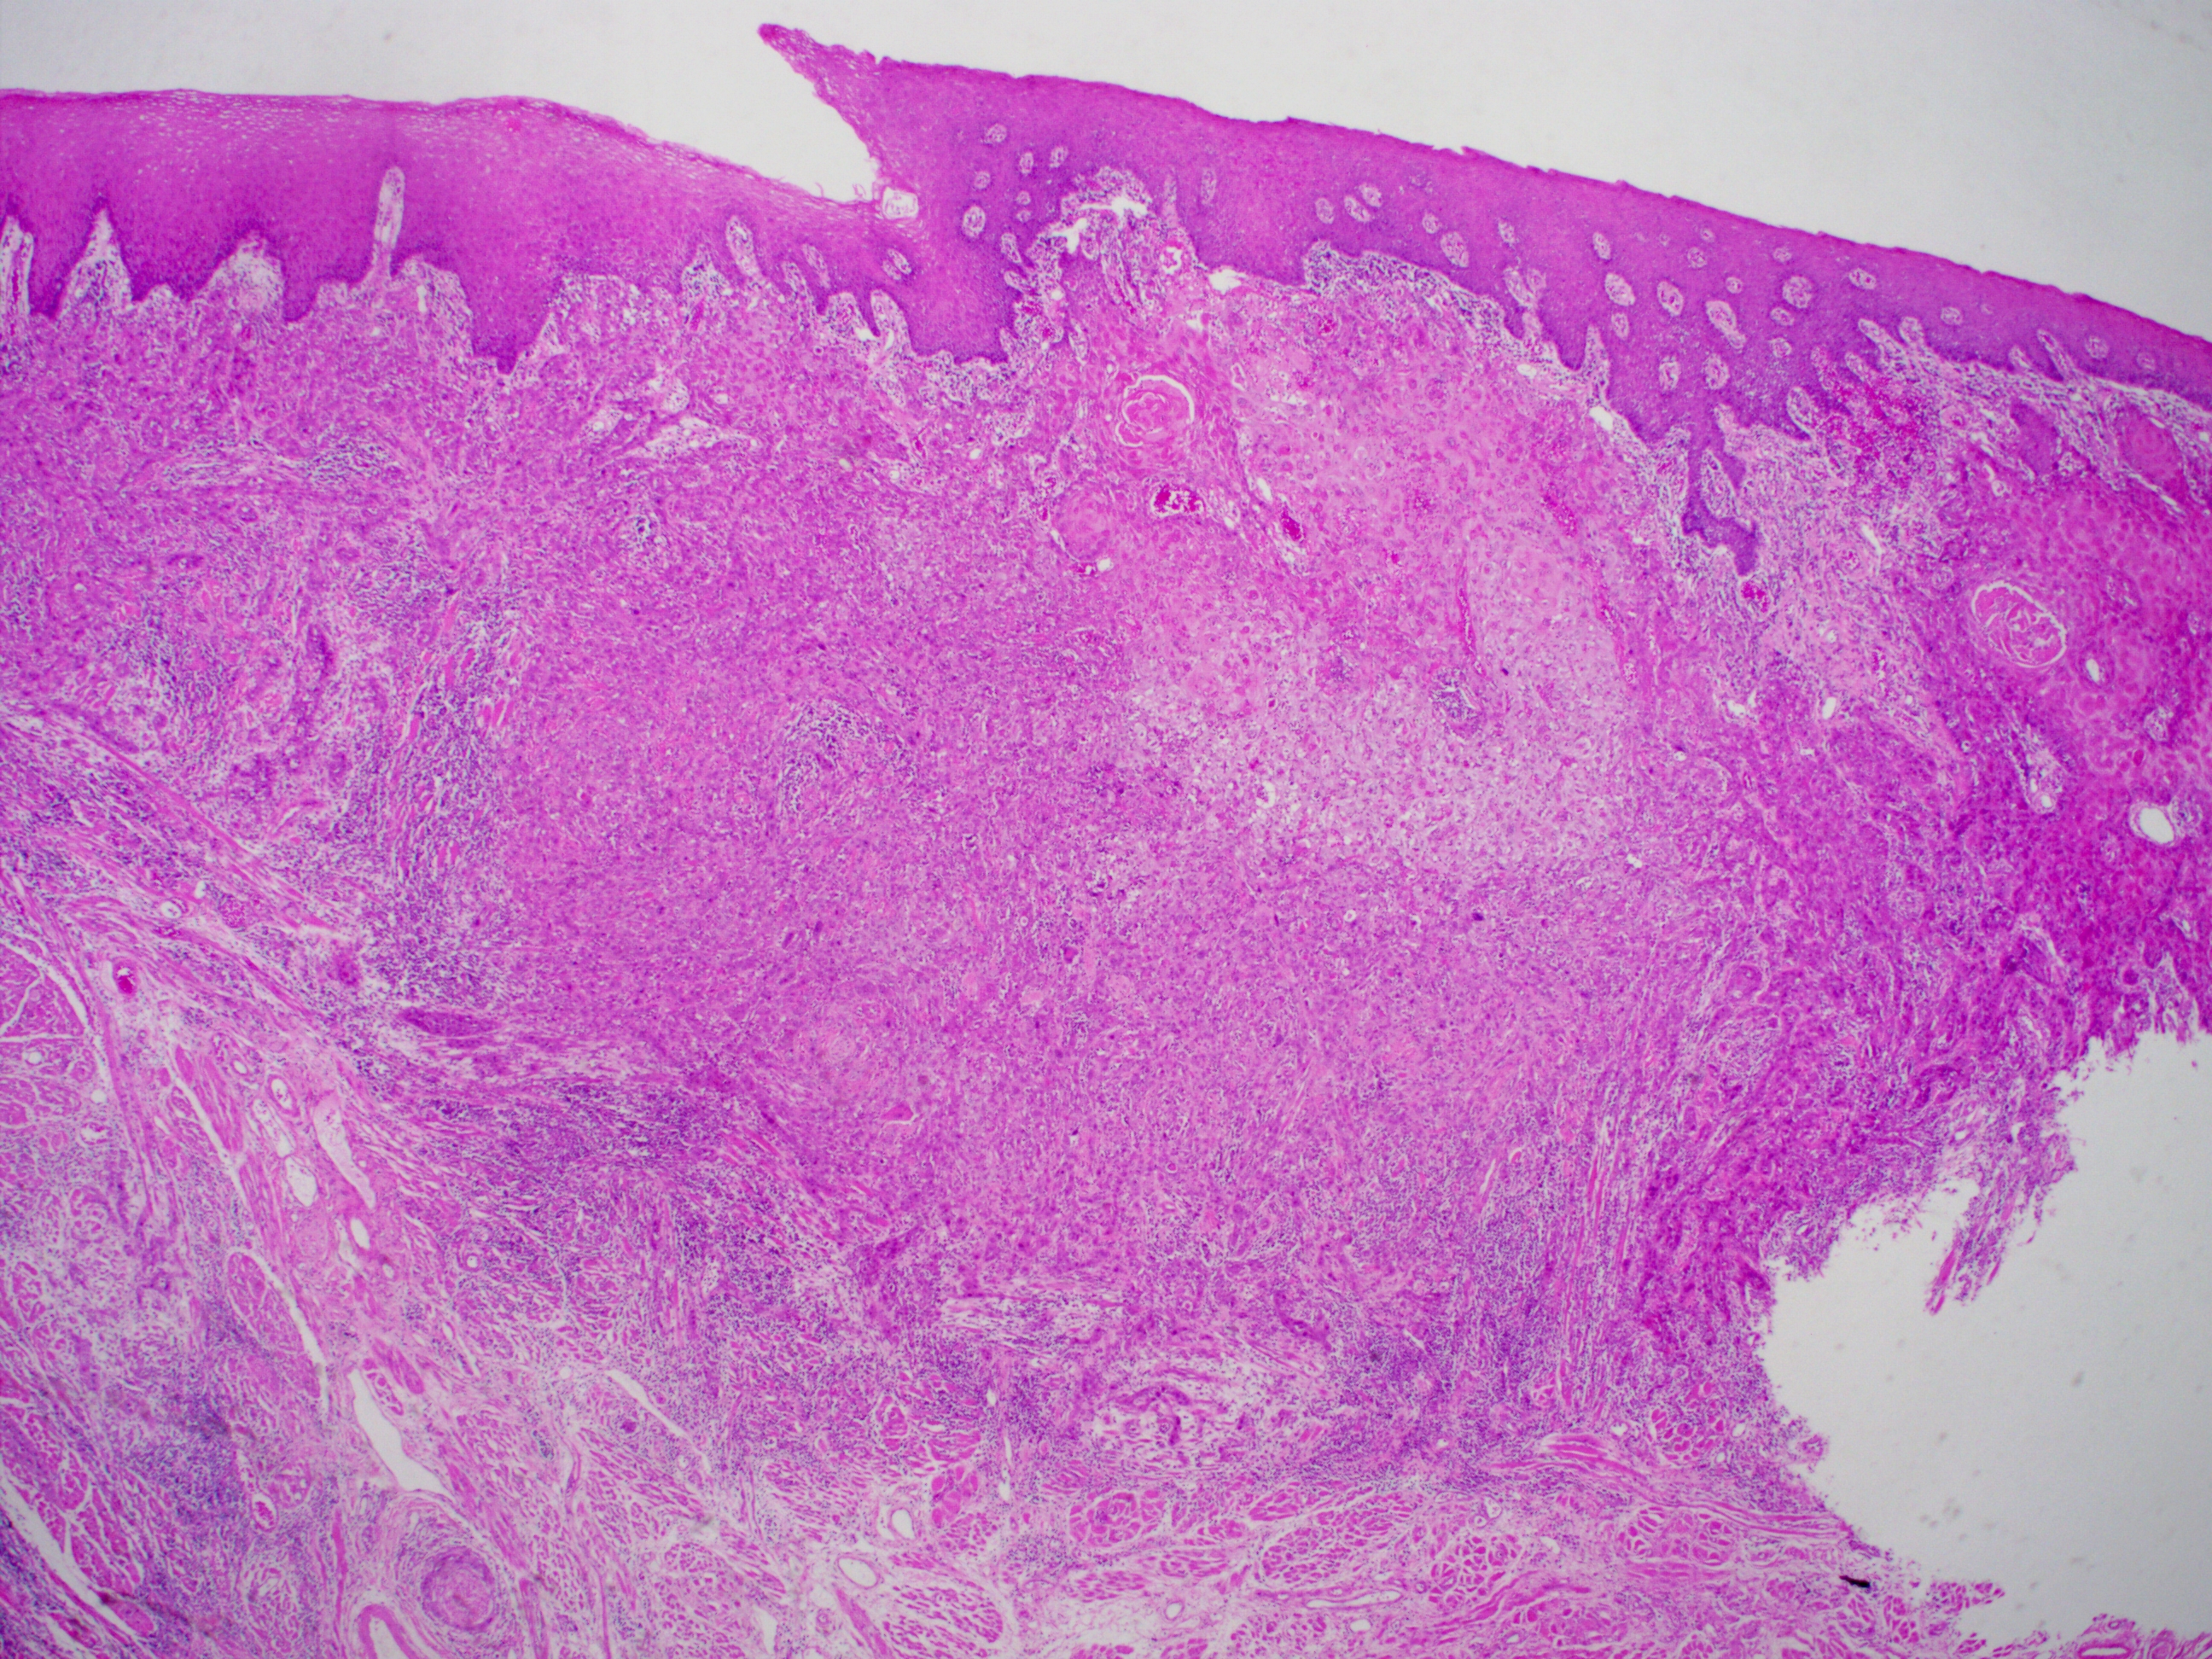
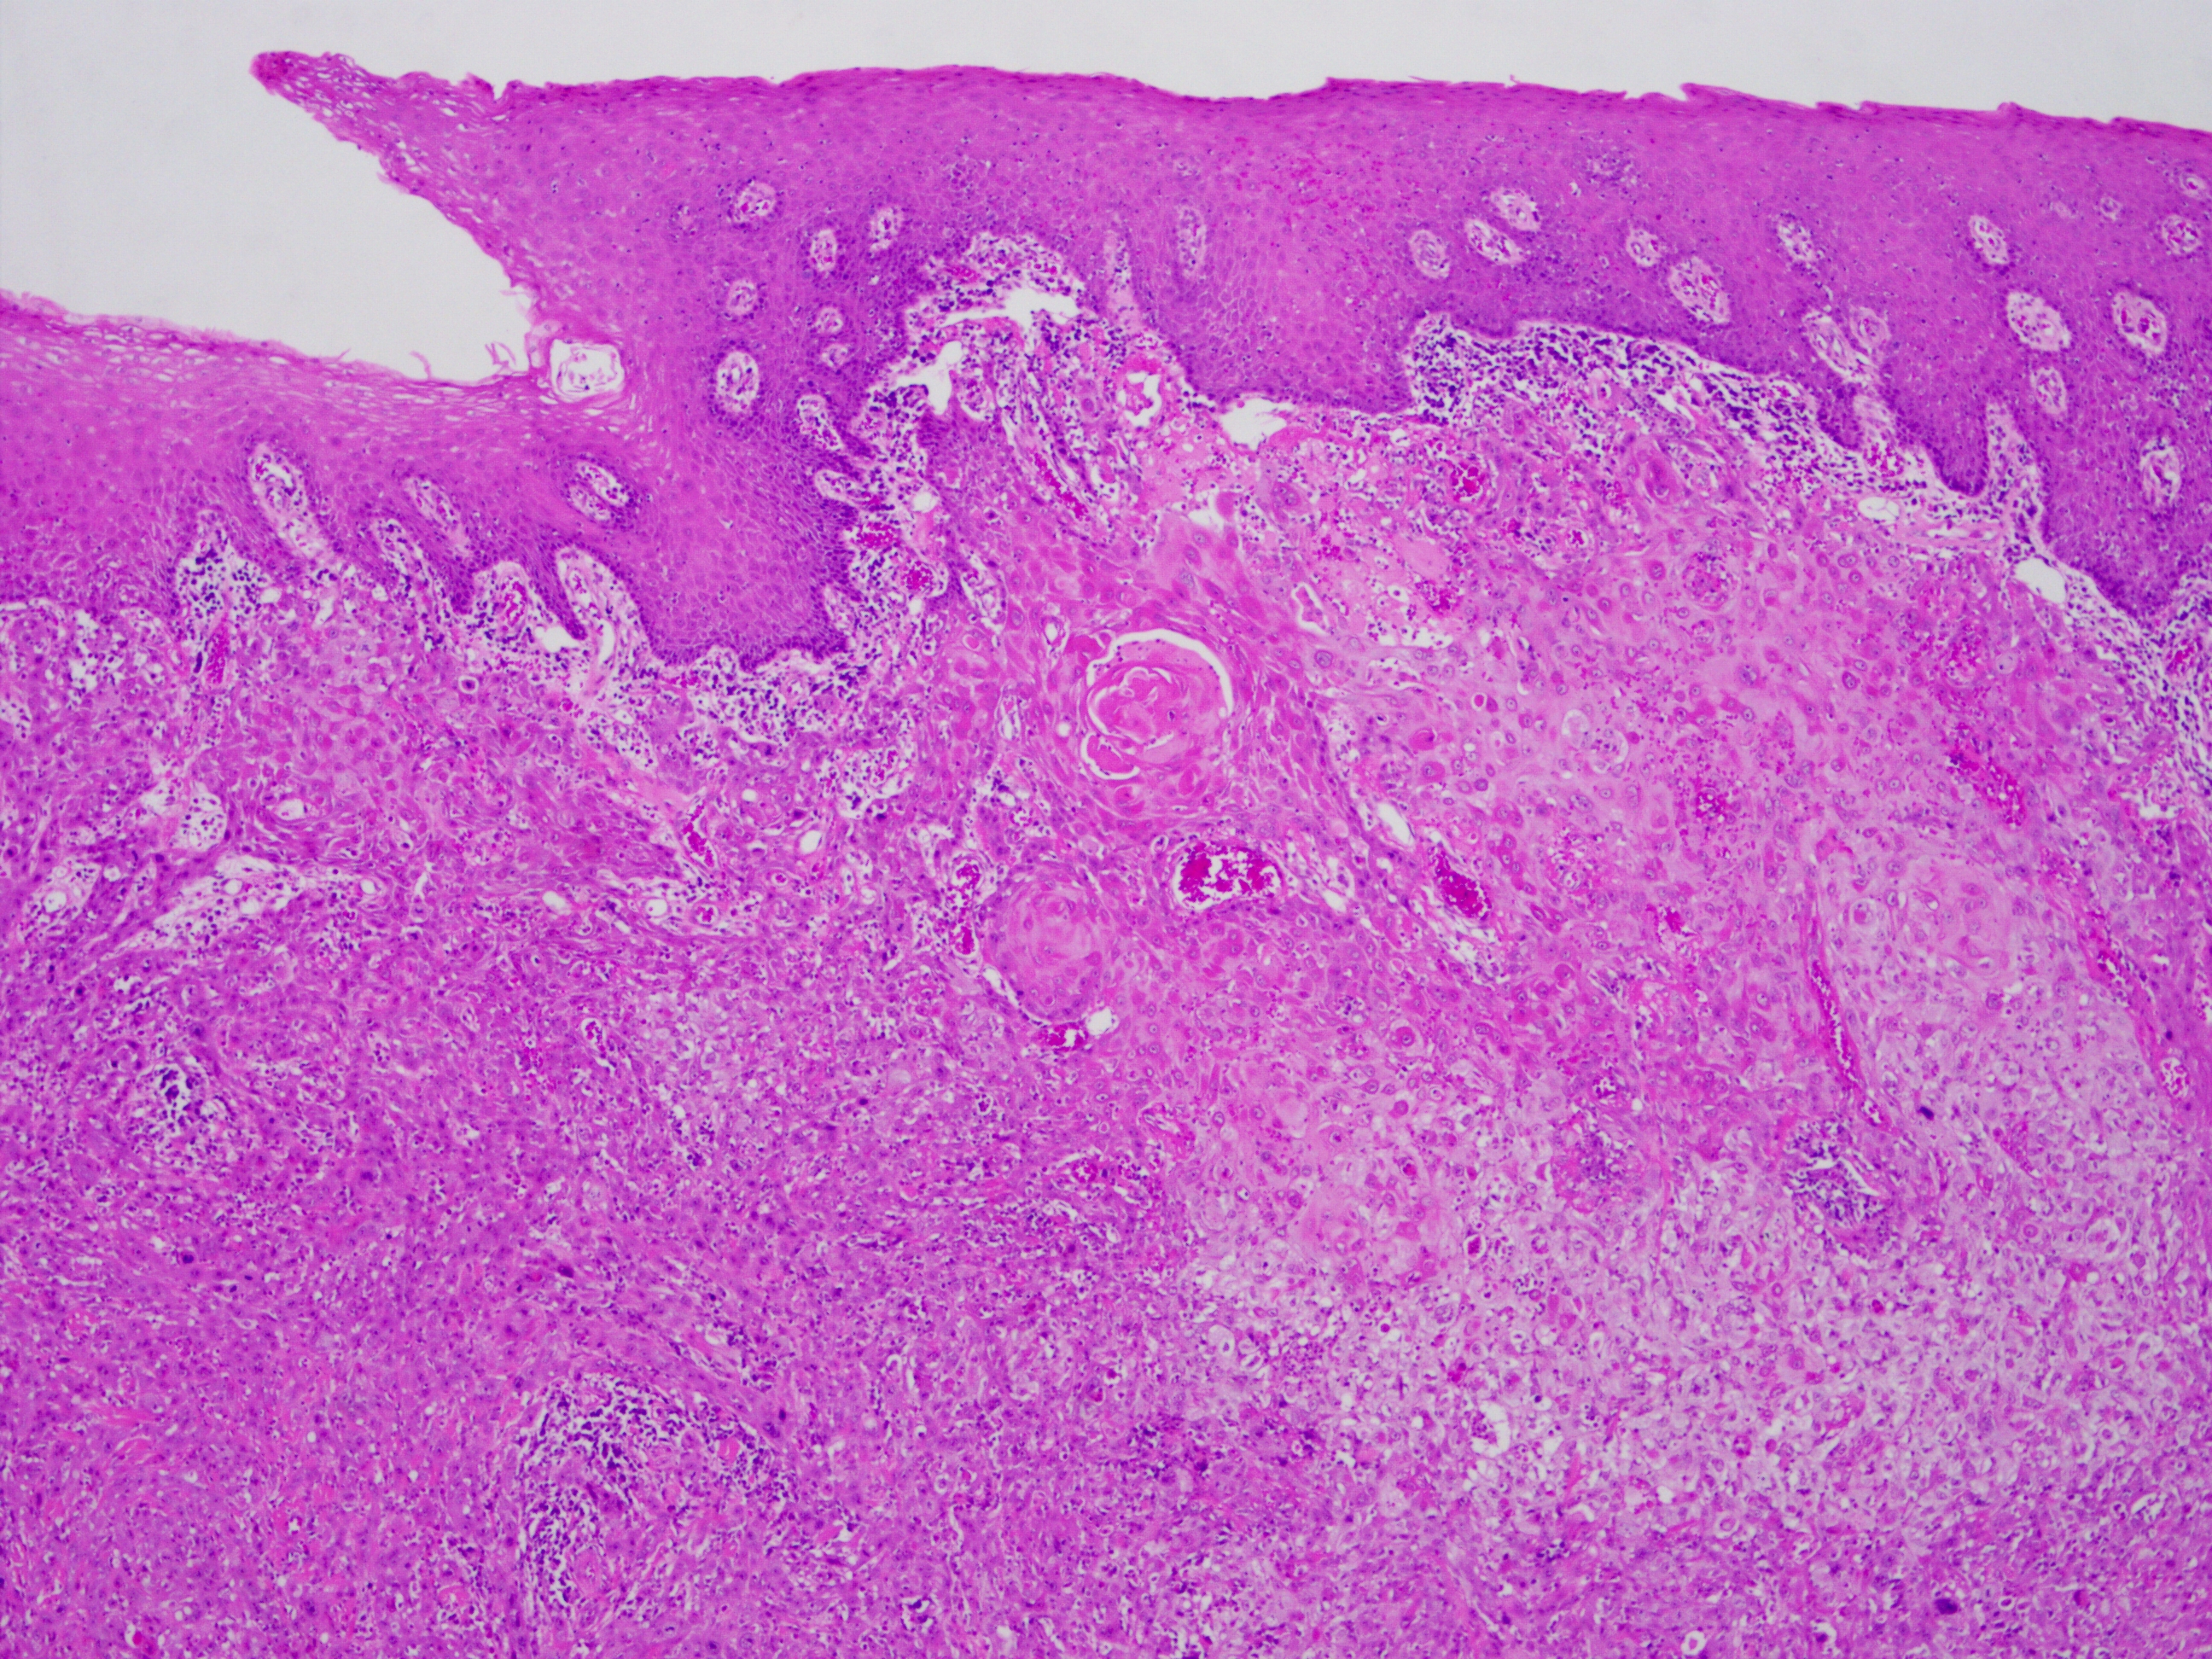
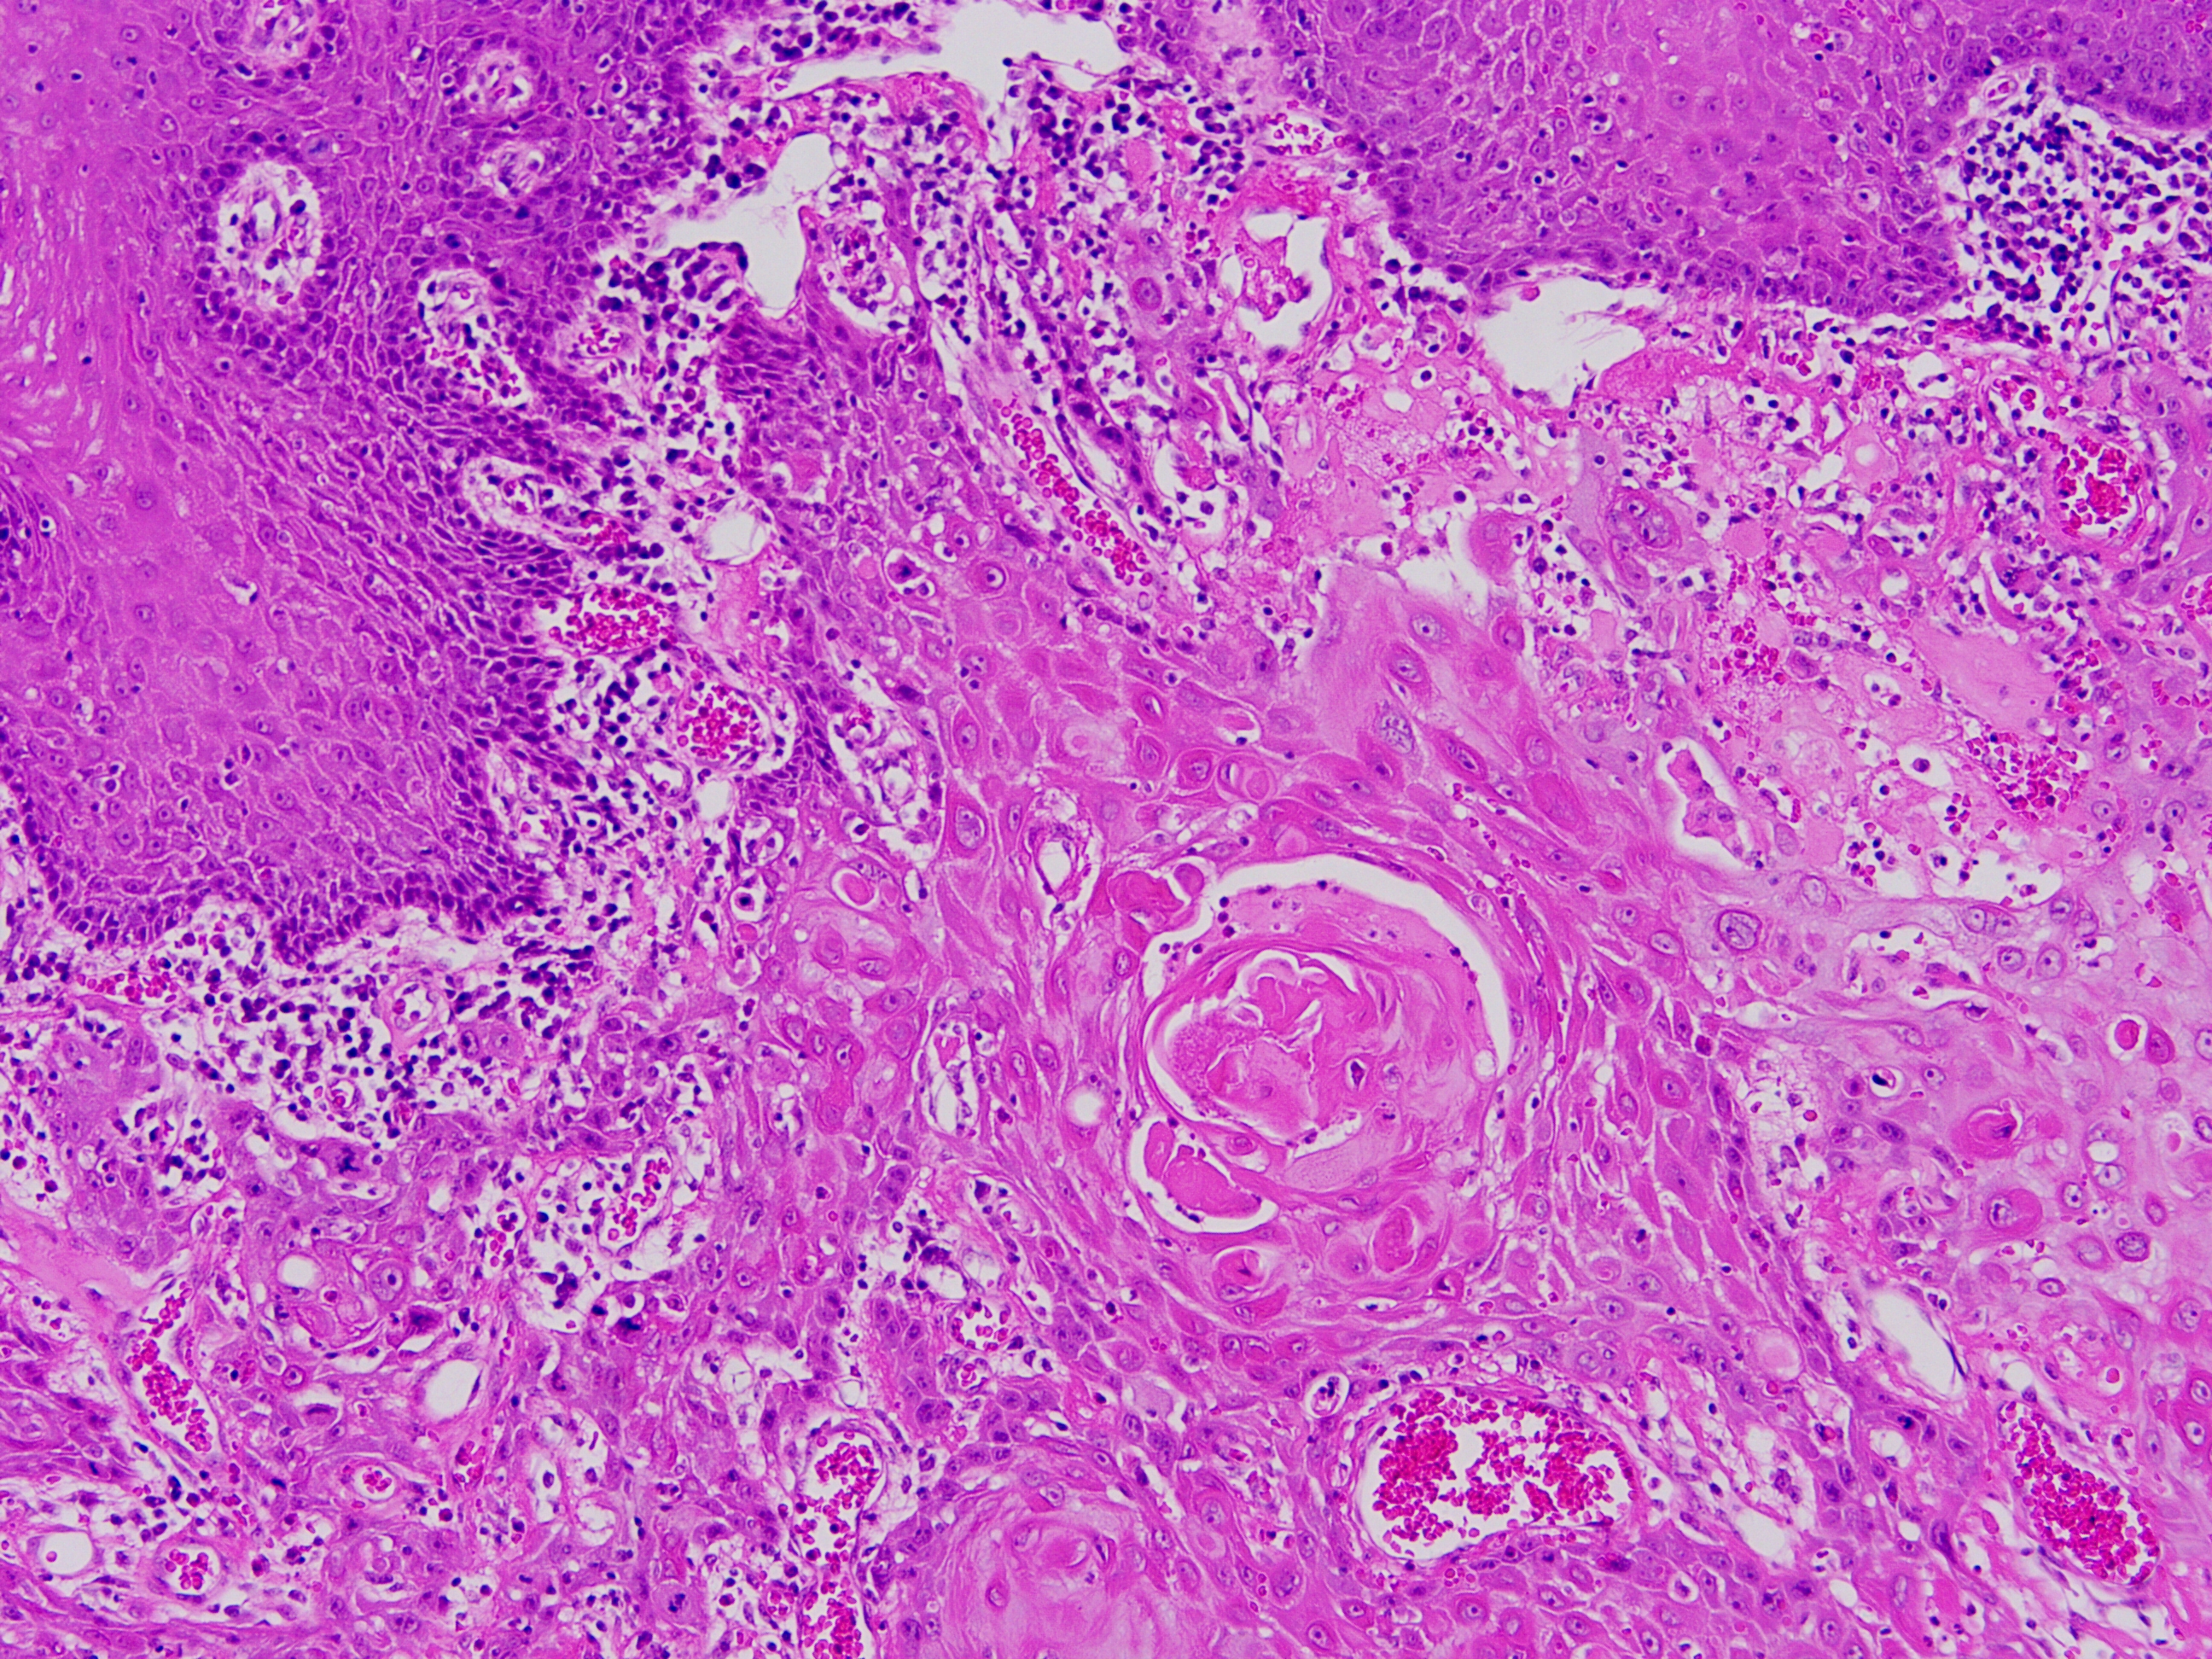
H&E-stained tissue from a patient who had surgery for a lesion of the tongue. The photos show the lesion at original magnifications of x20, x40 and x100, in that order.
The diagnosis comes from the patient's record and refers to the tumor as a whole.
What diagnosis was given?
Squamous cell carcinoma.